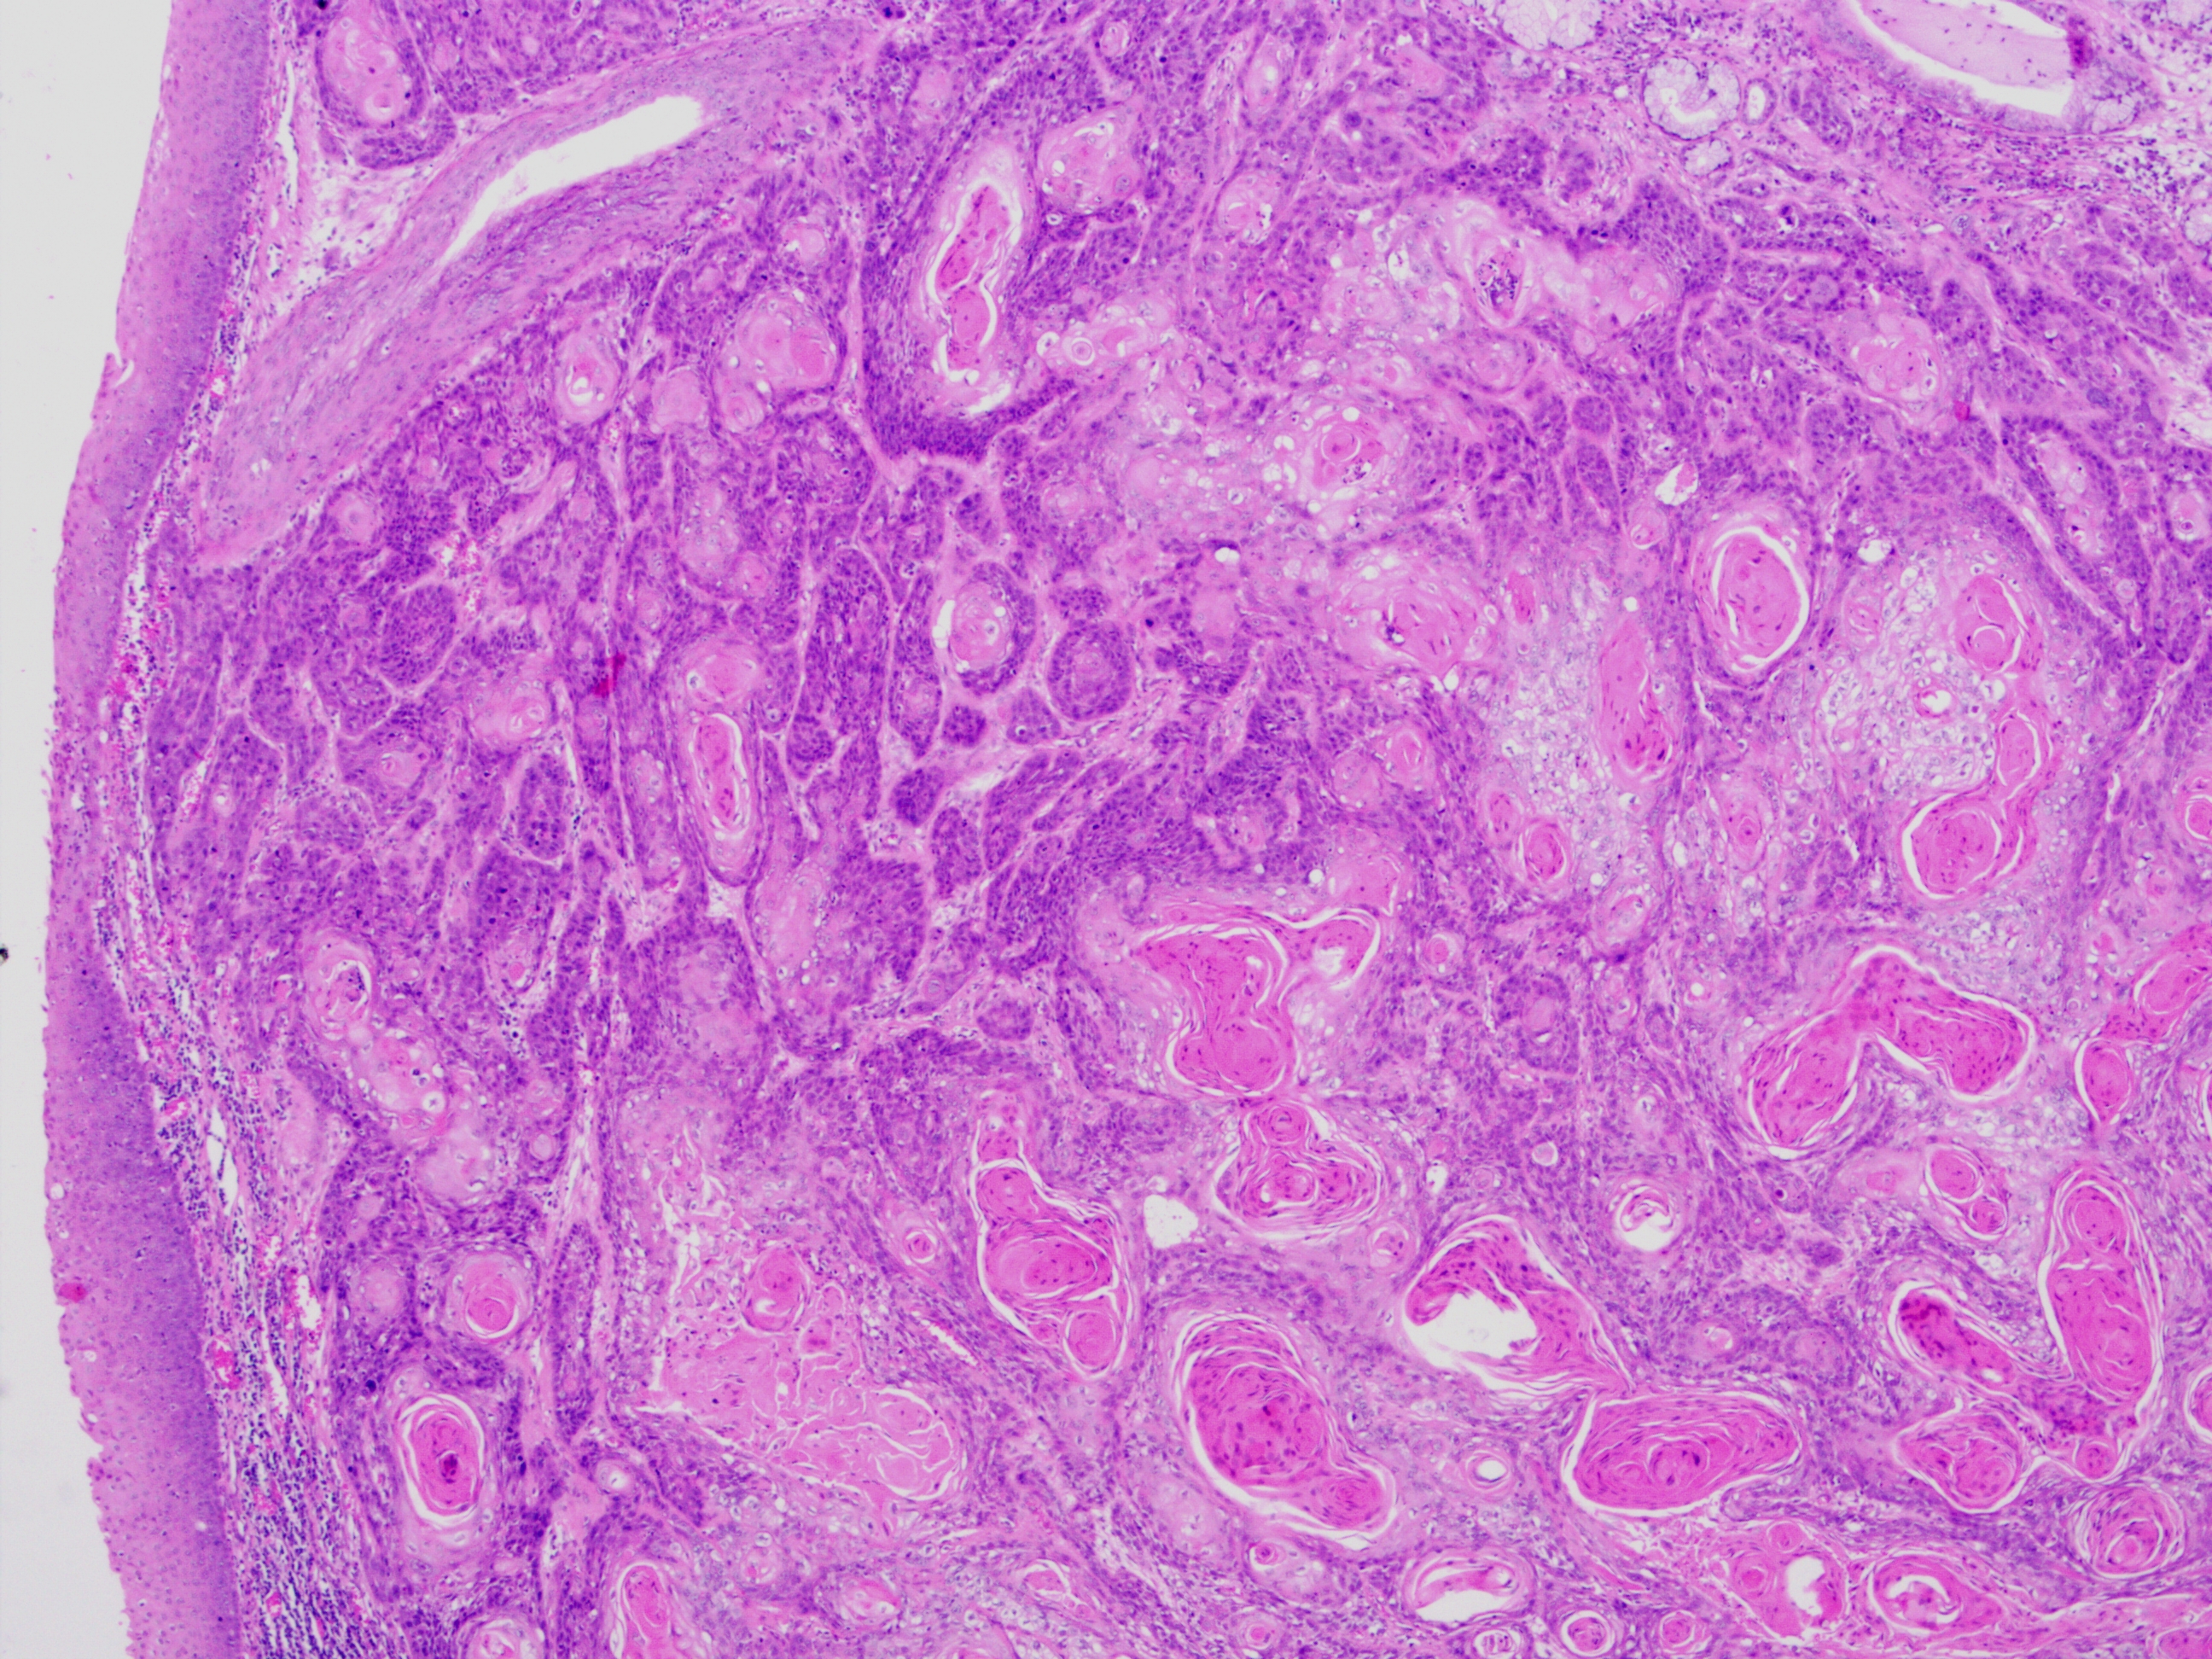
(H&E, total magnification 40×)
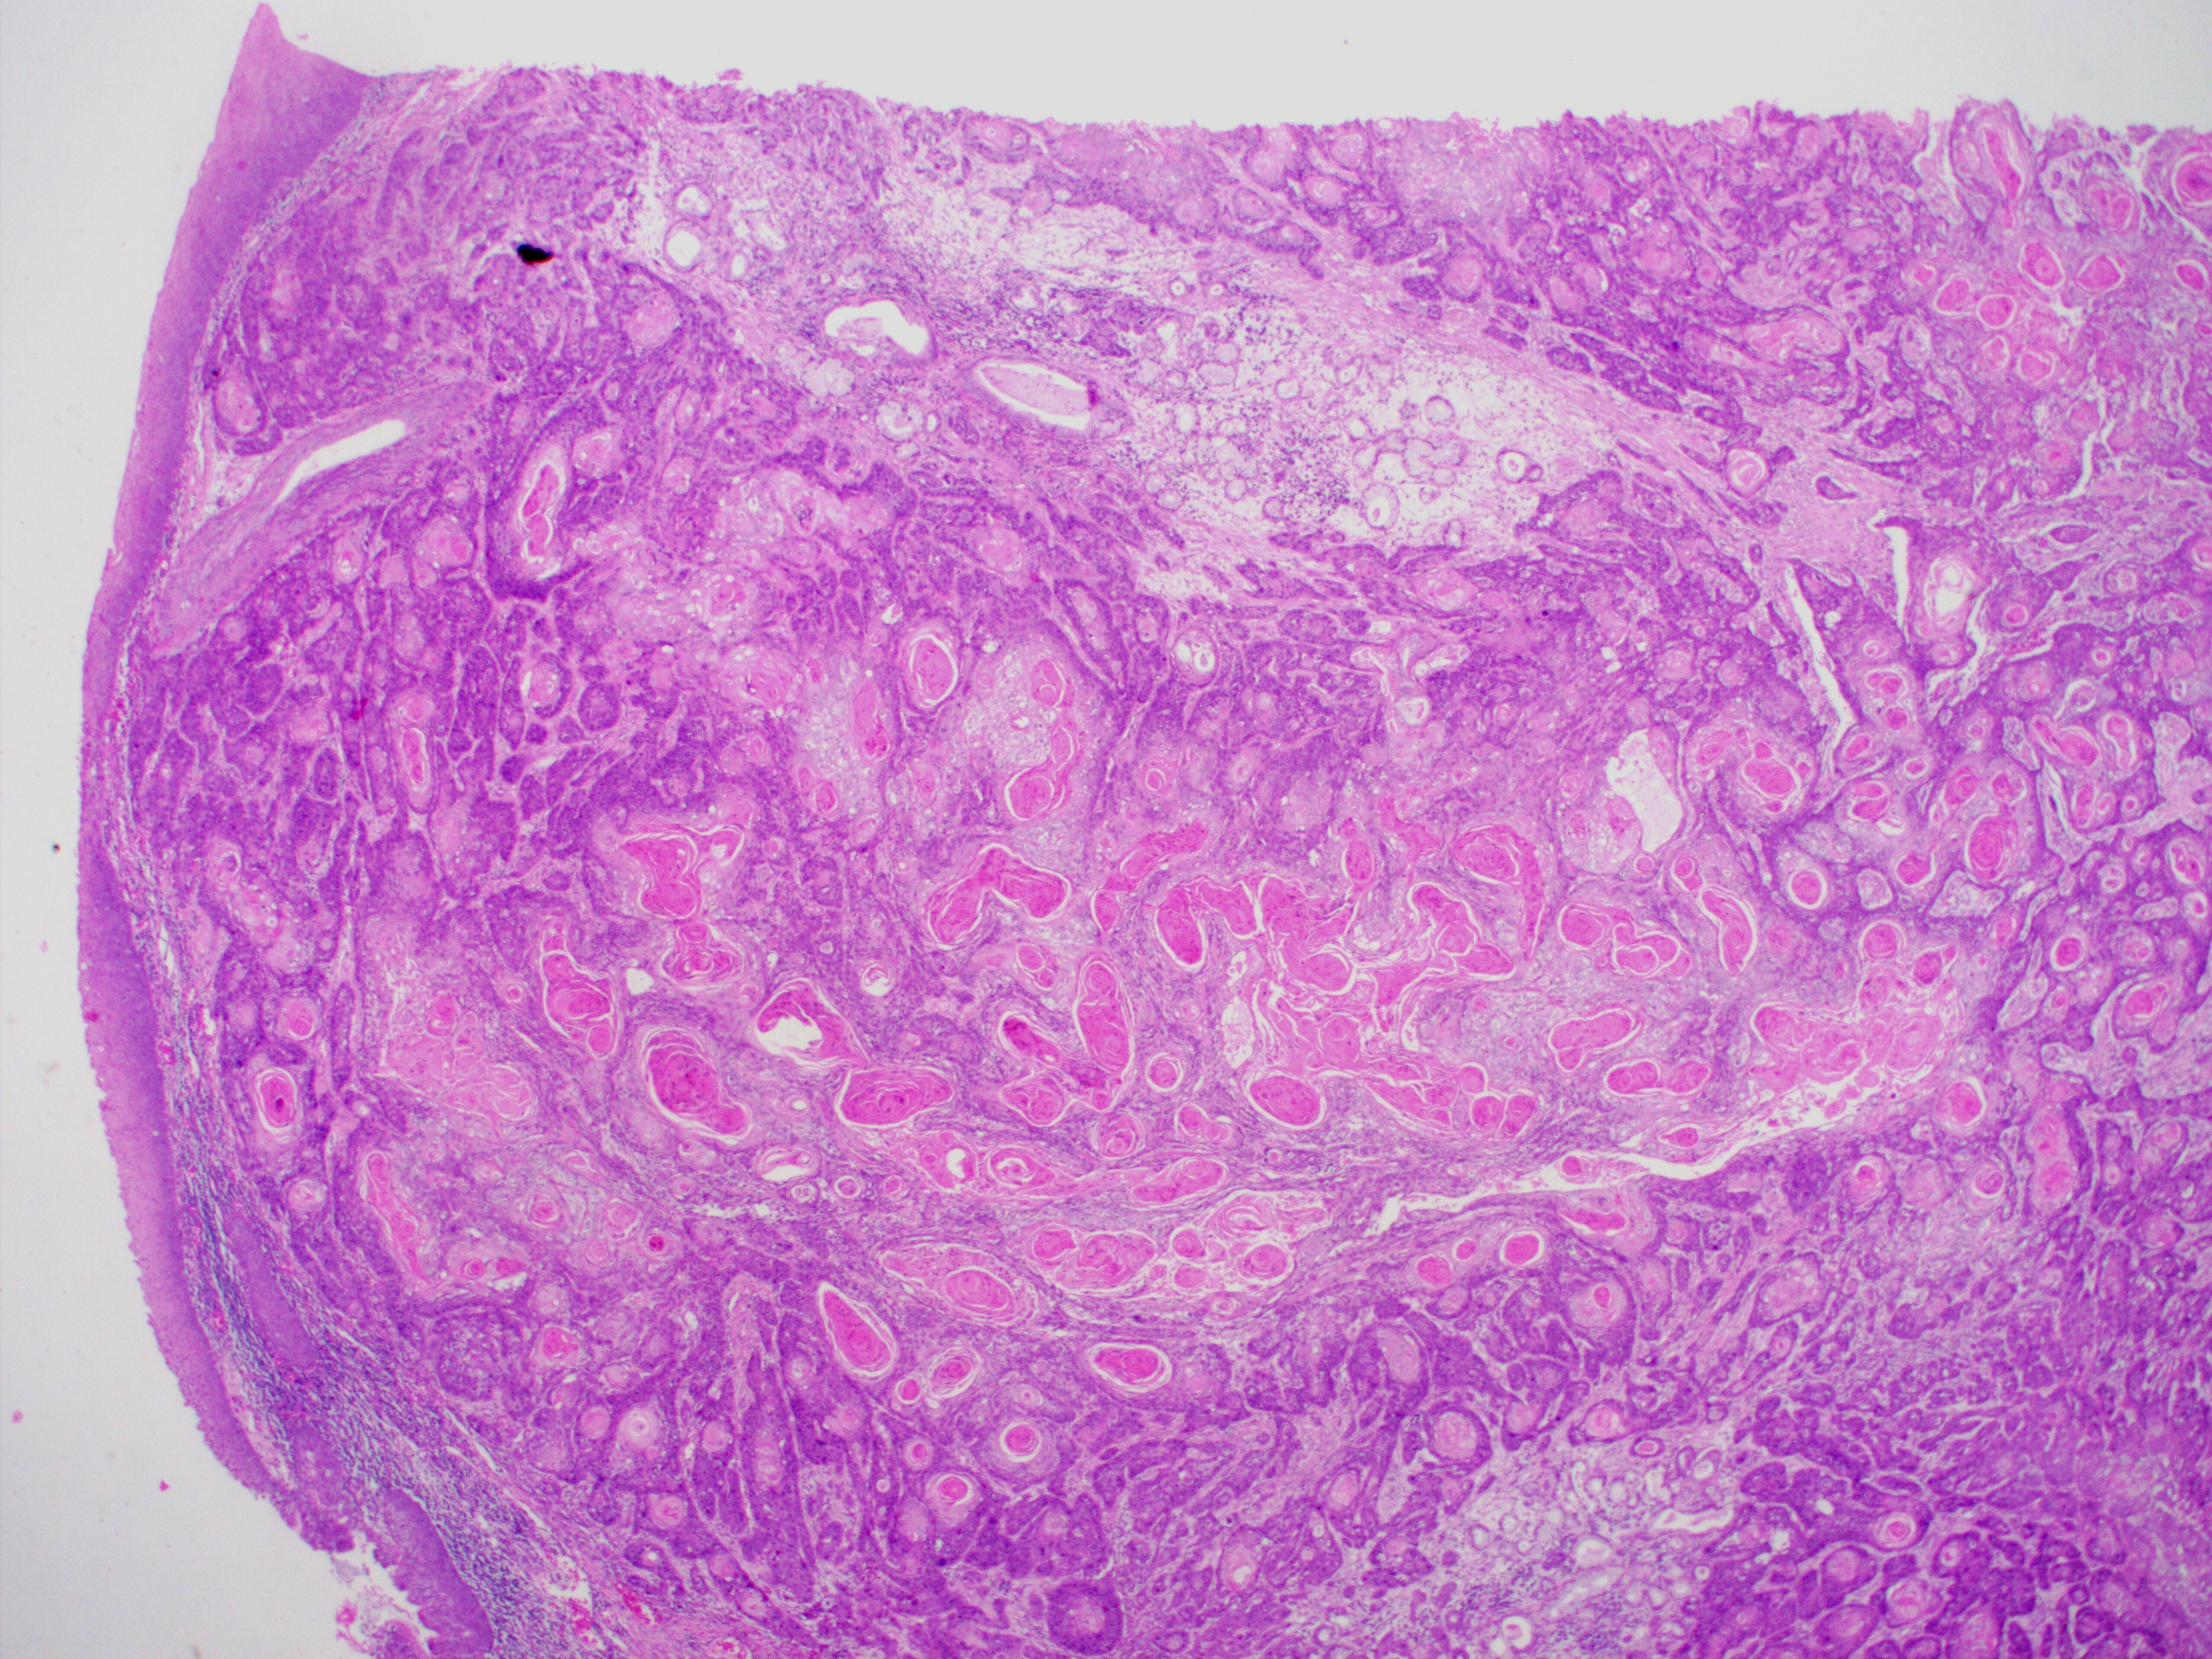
(H&E, total magnification 20×)
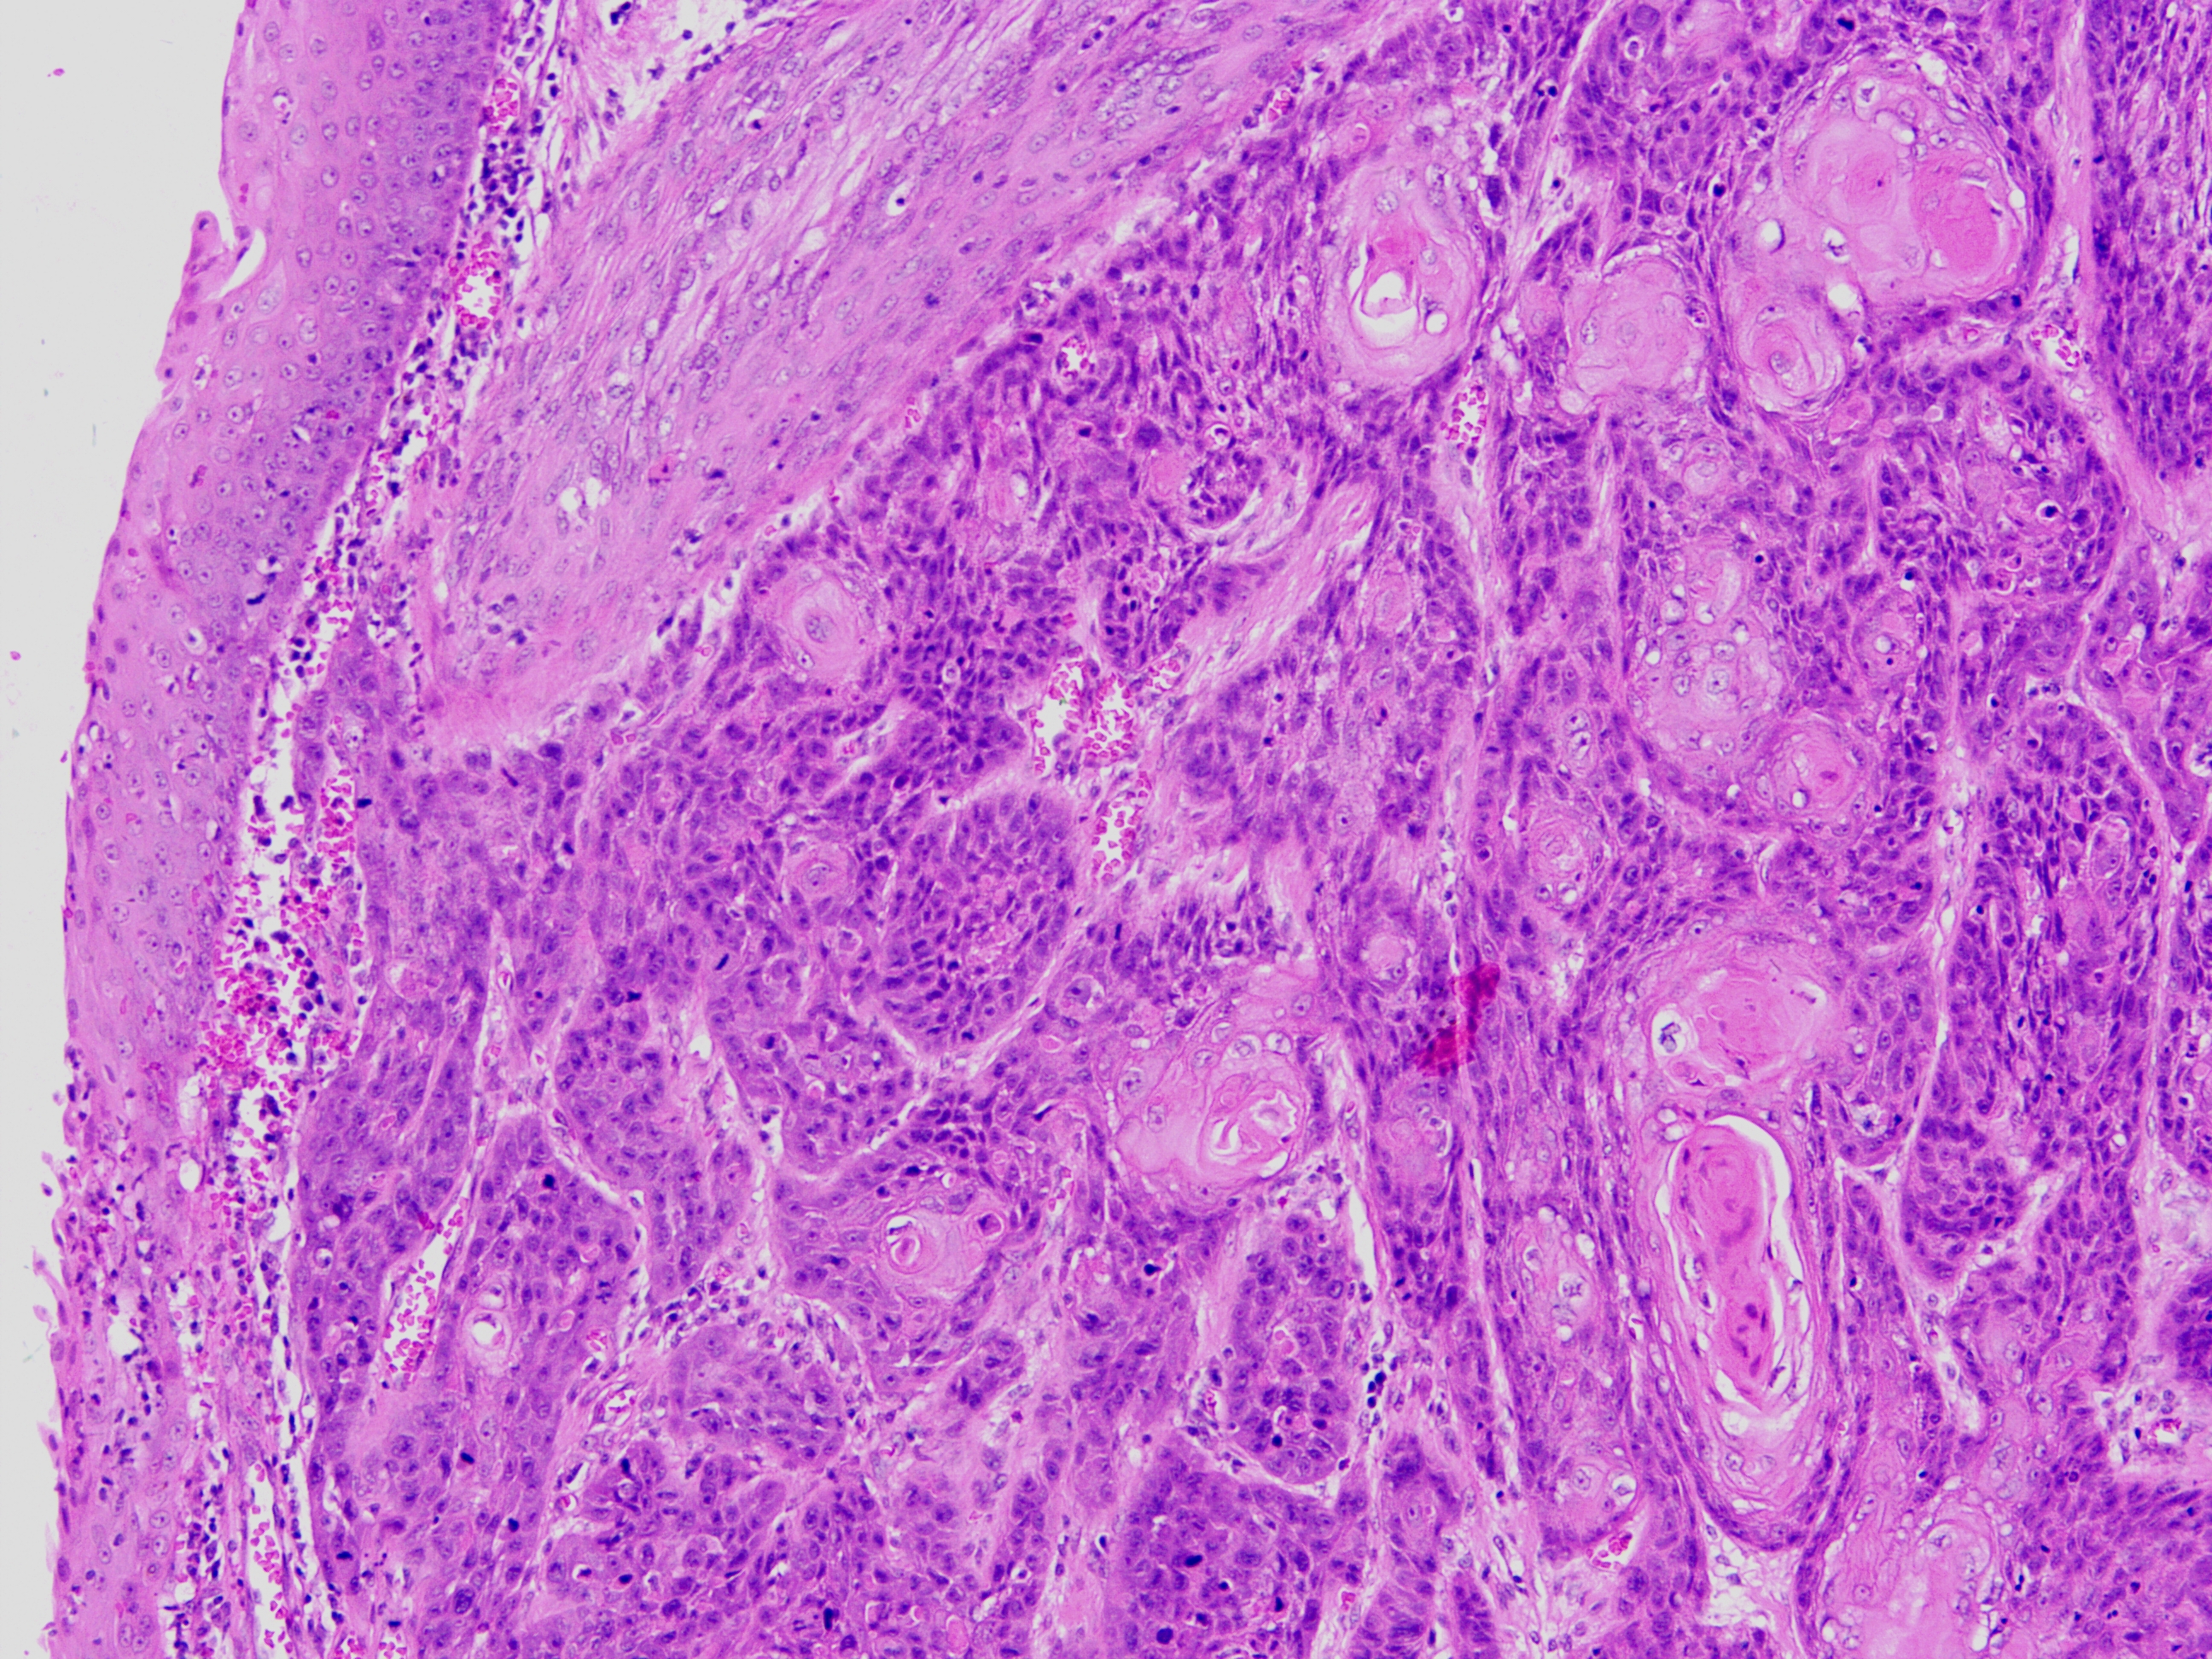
(H&E, total magnification 100×)
H&E section from the oropharynx or palate showing the tumor.
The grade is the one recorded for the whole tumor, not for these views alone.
The recorded diagnosis is well differentiated squamous cell carcinoma (G1).